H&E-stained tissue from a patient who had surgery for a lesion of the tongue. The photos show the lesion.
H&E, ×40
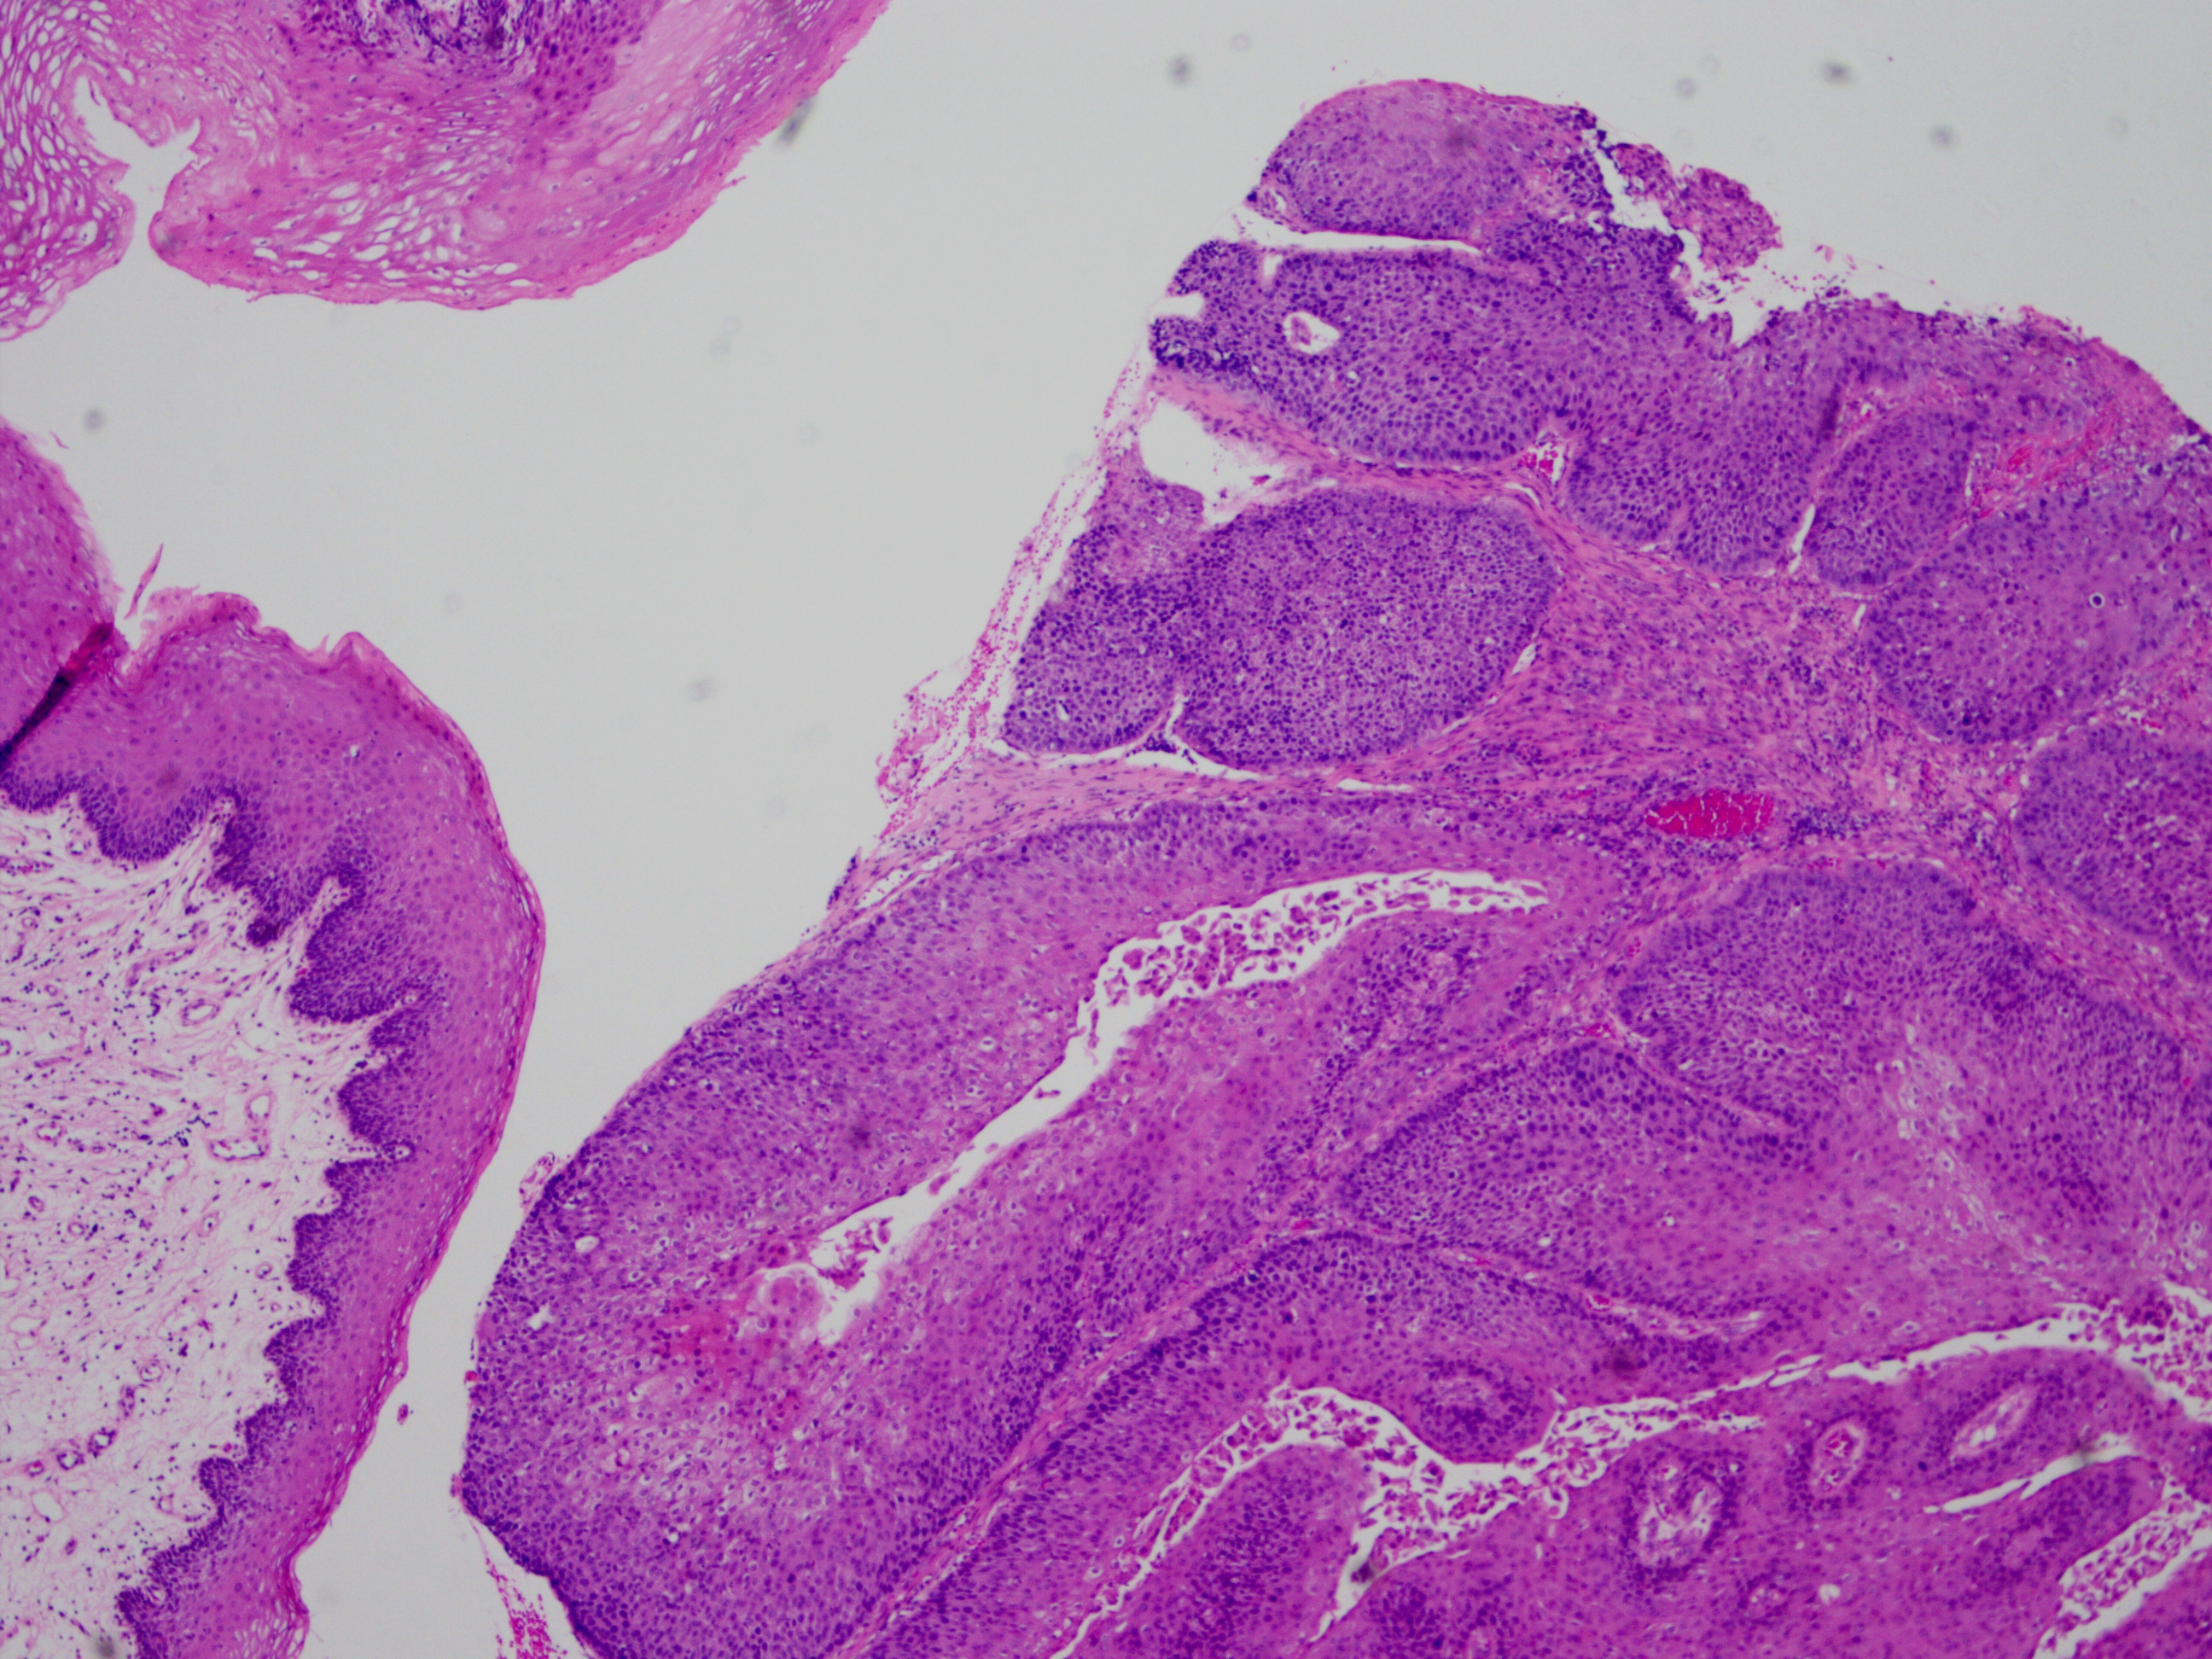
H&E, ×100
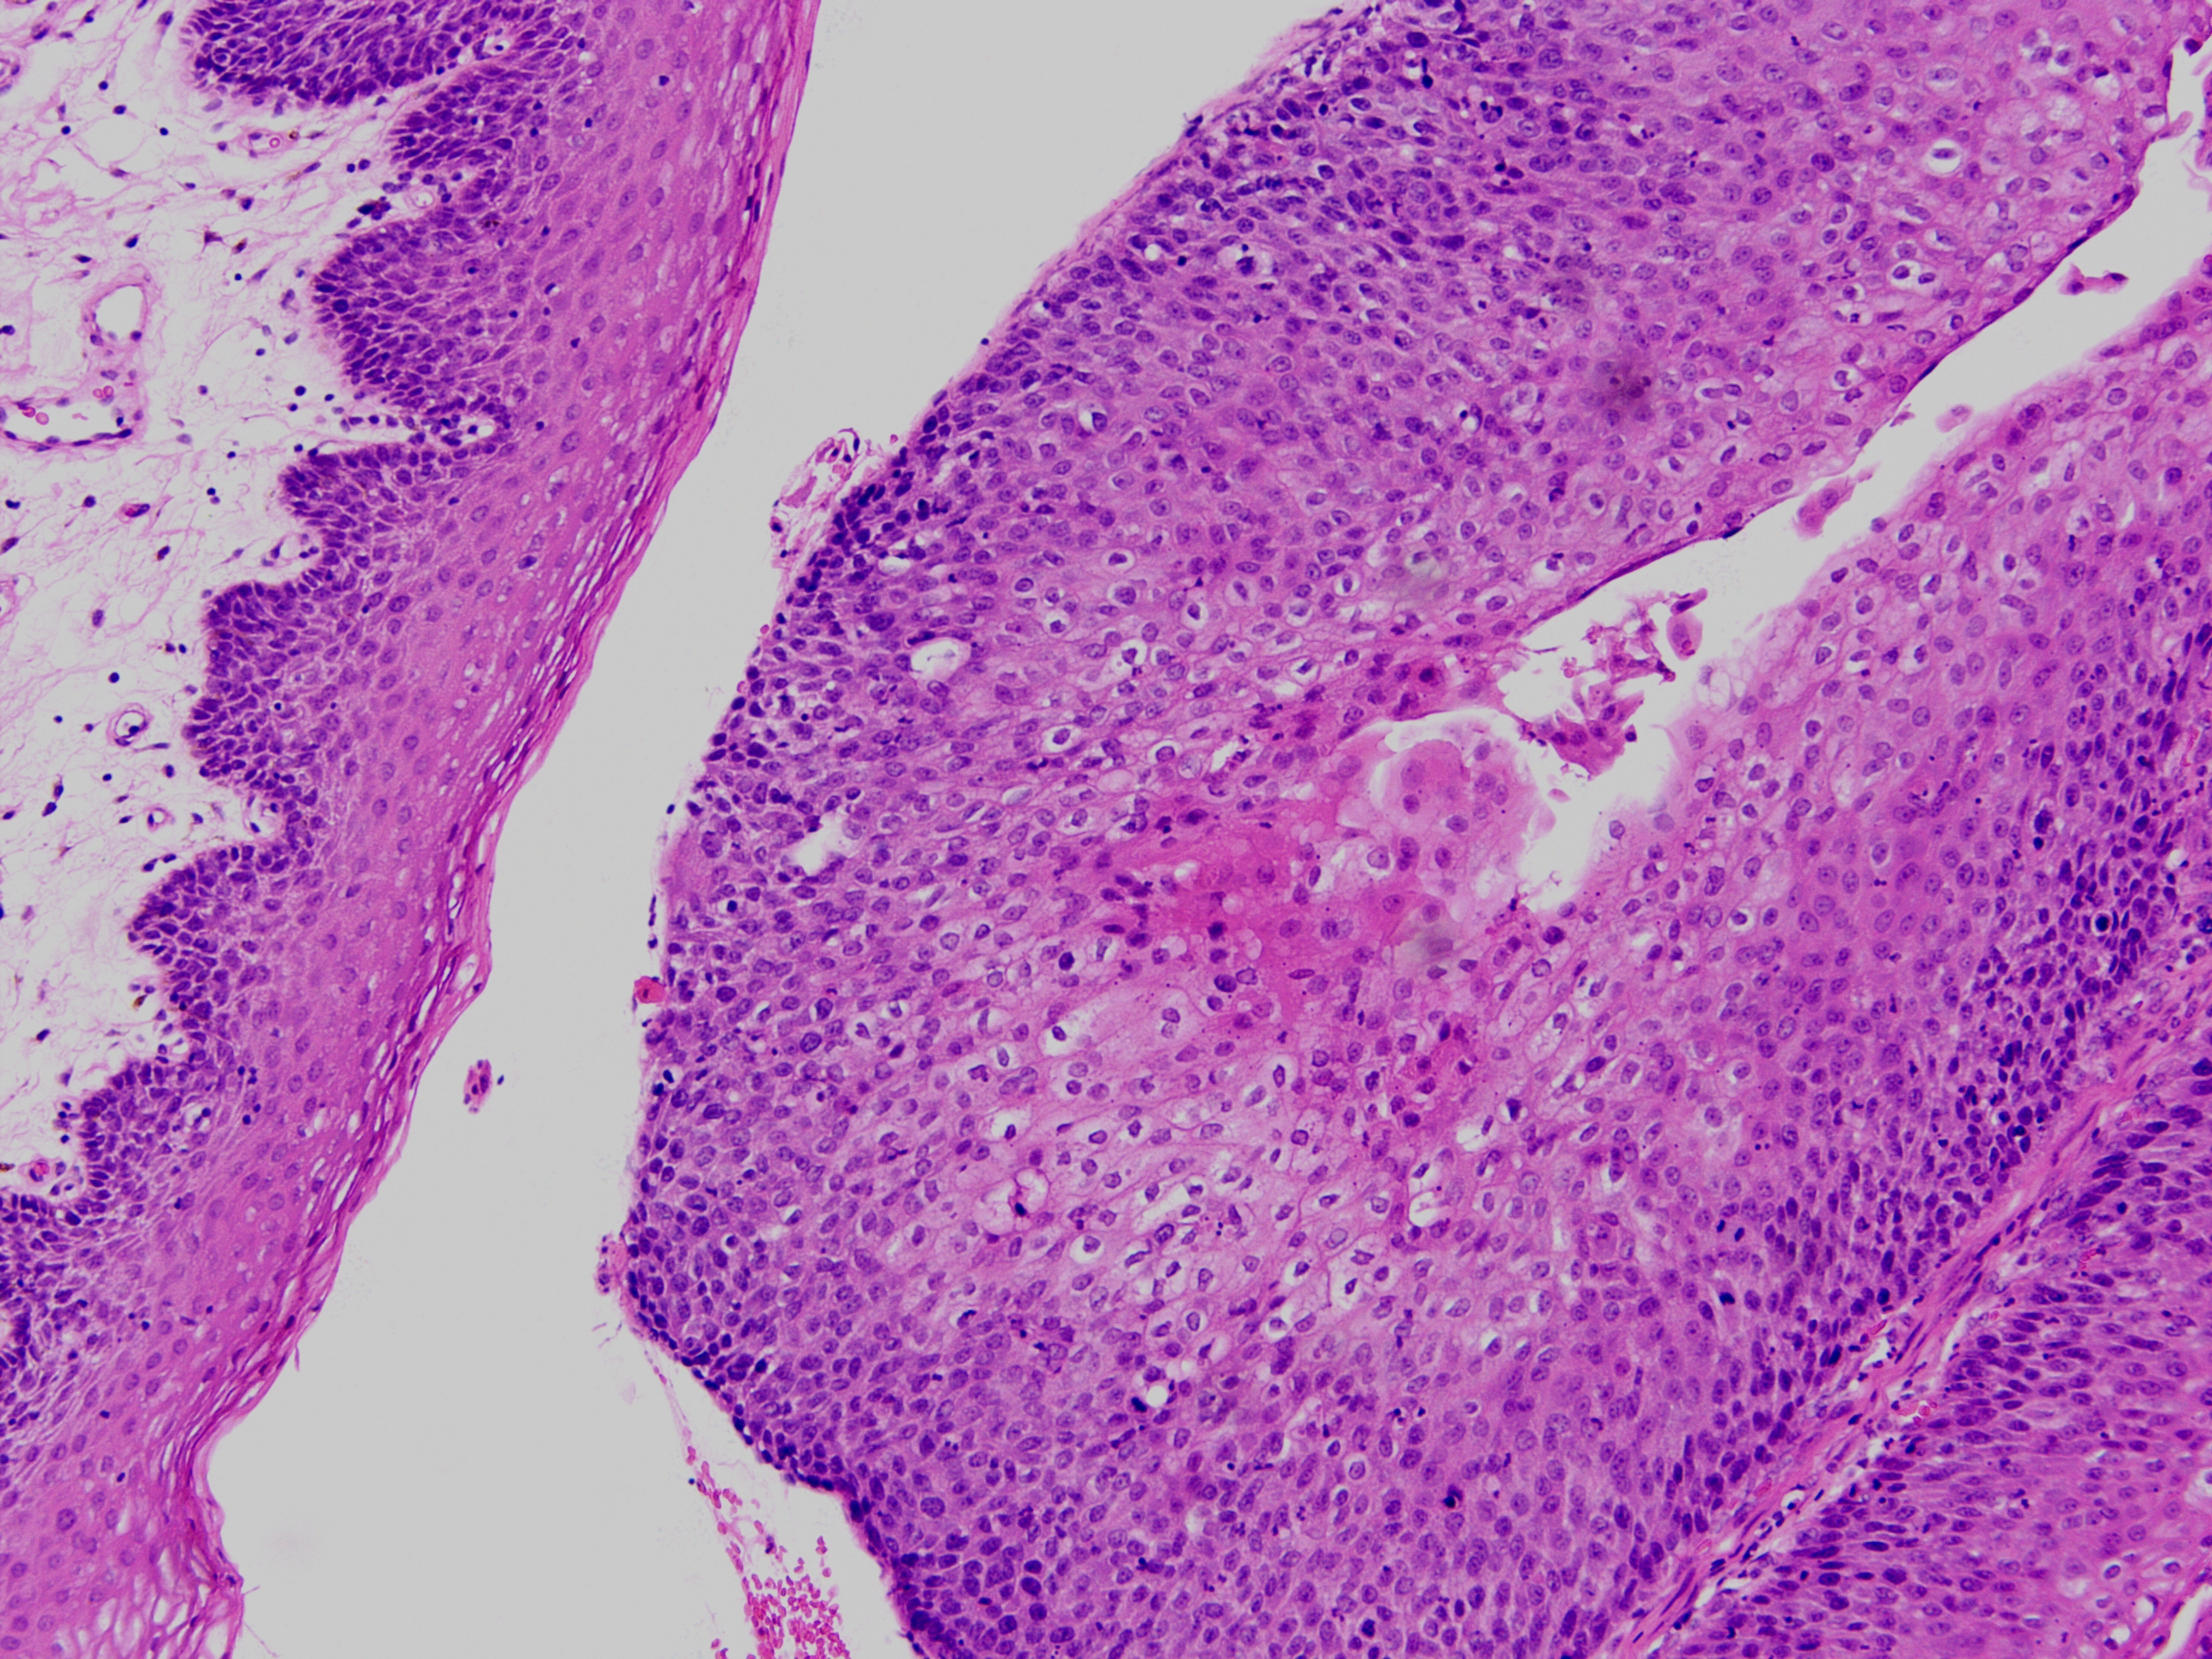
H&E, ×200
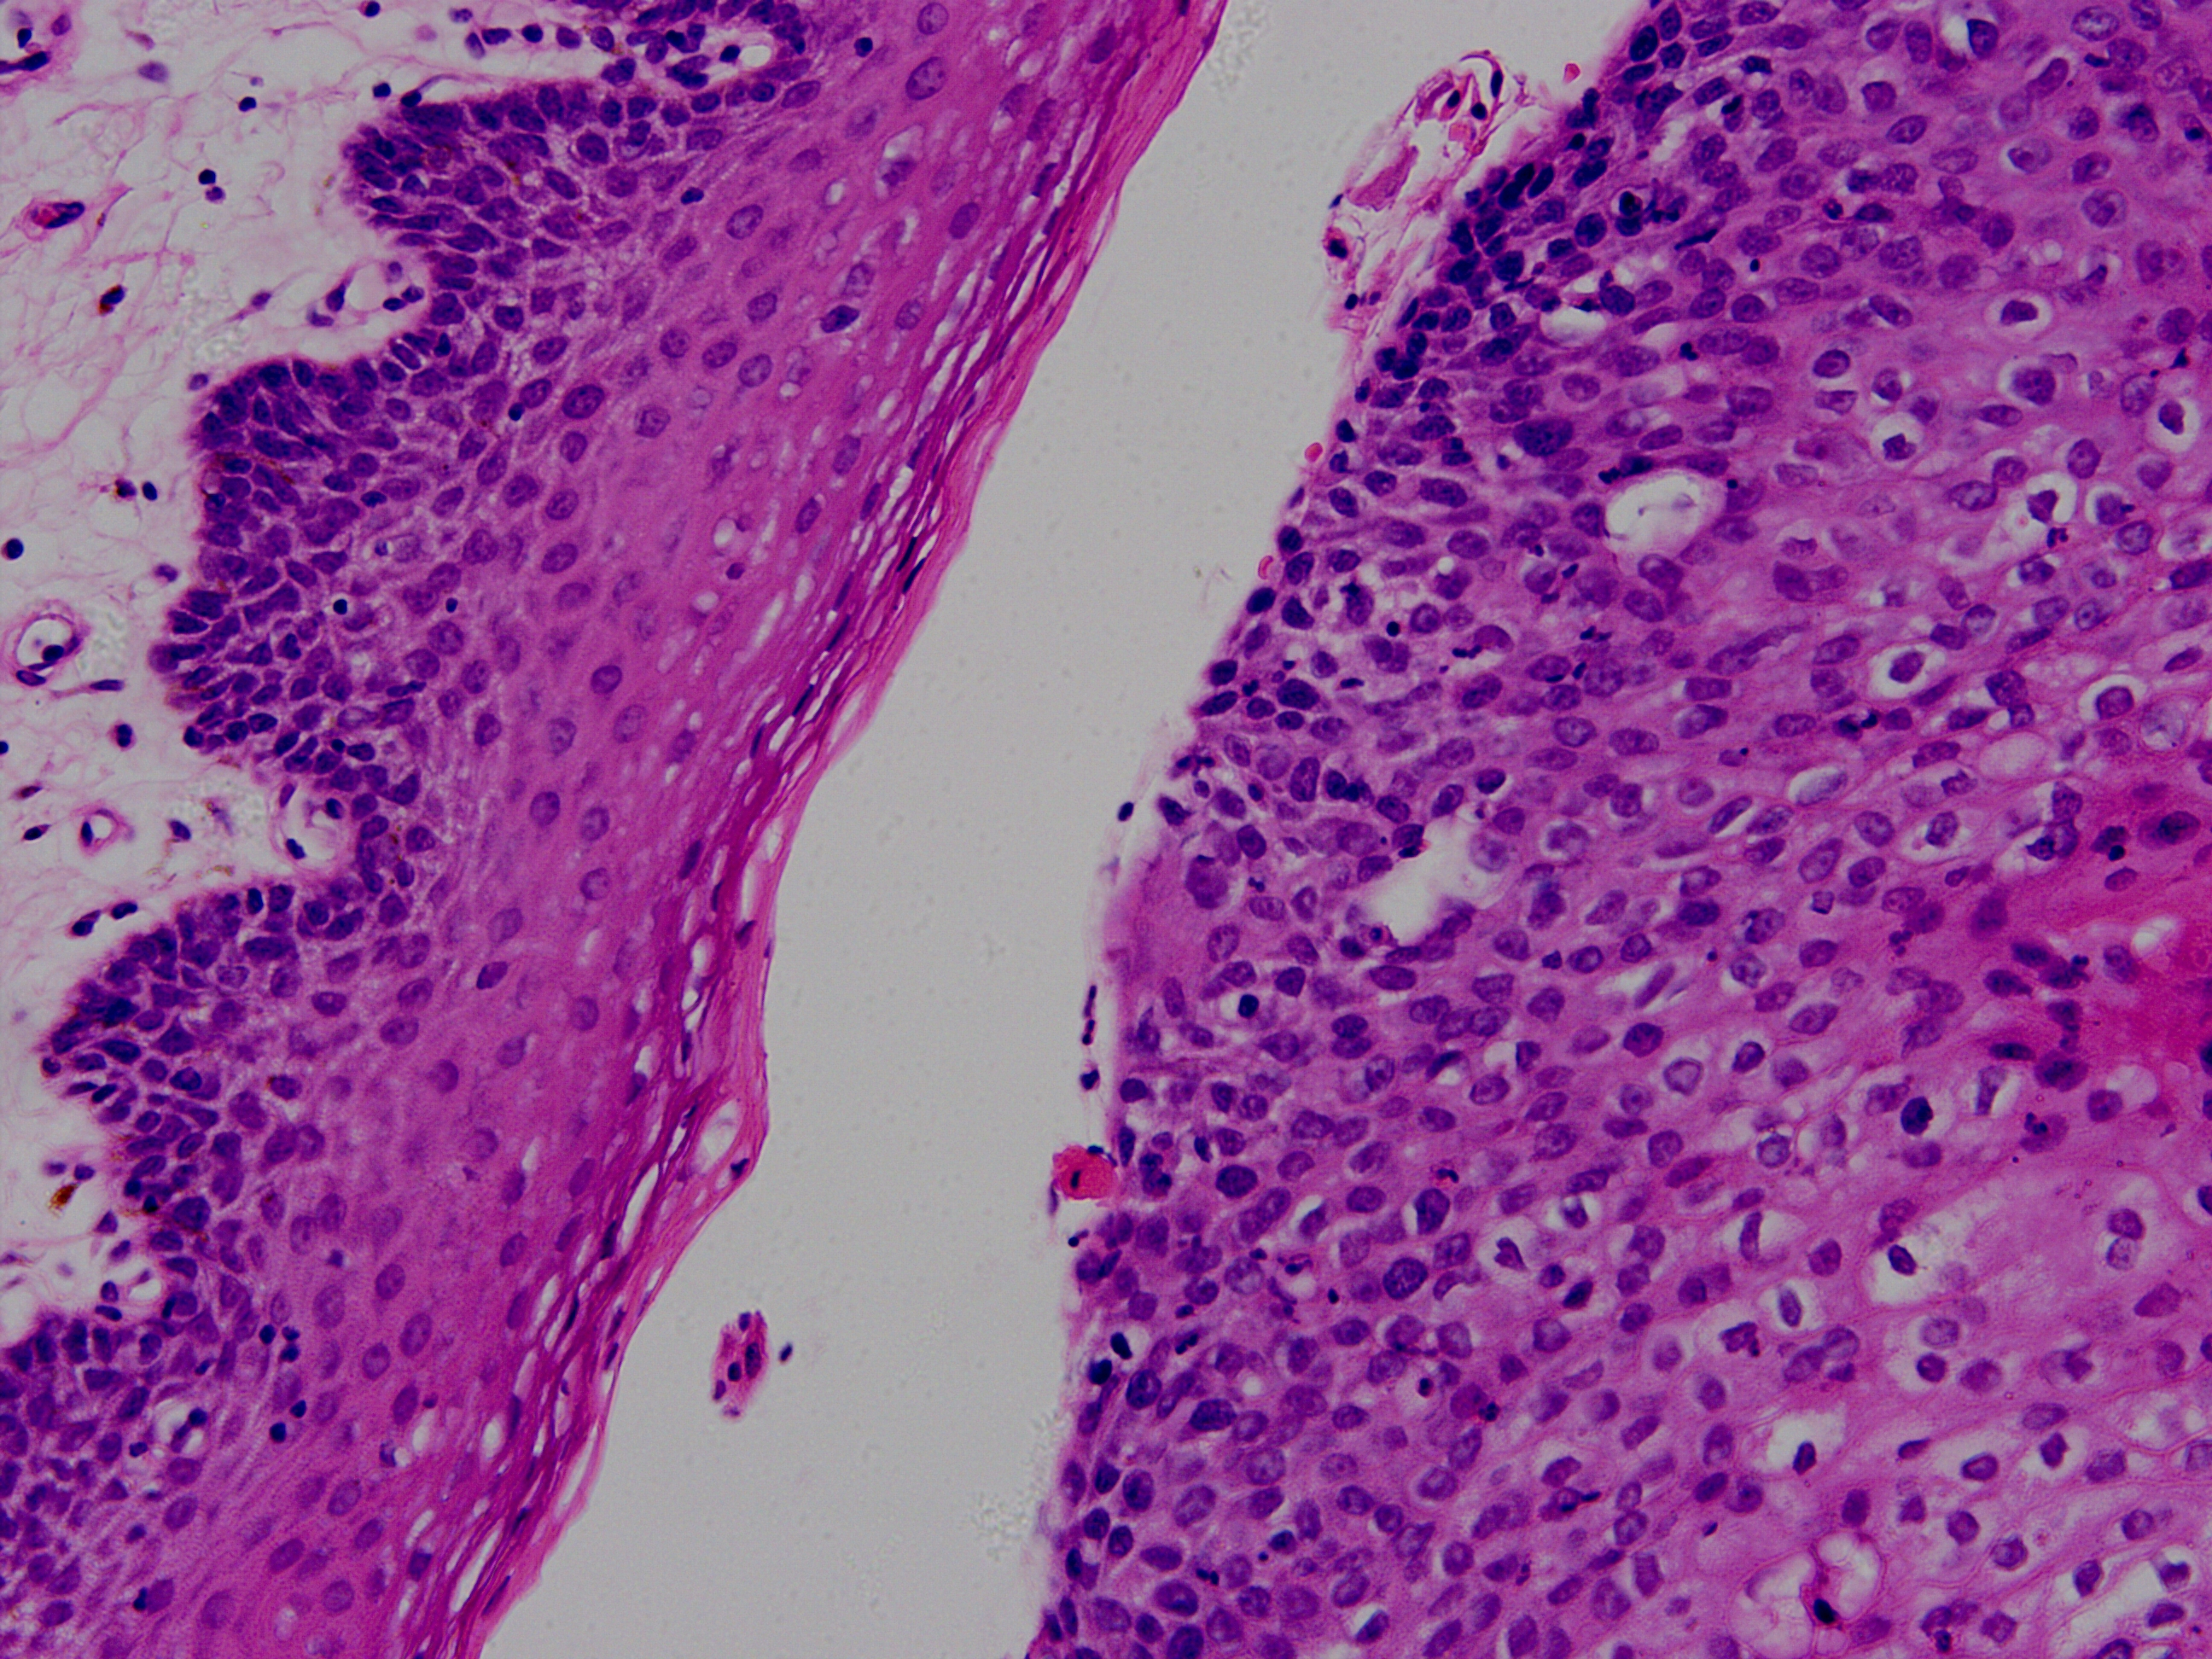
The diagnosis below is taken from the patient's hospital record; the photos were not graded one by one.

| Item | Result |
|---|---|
| Diagnosis | oral squamous cell carcinoma |
| Histologic grade | well differentiated |